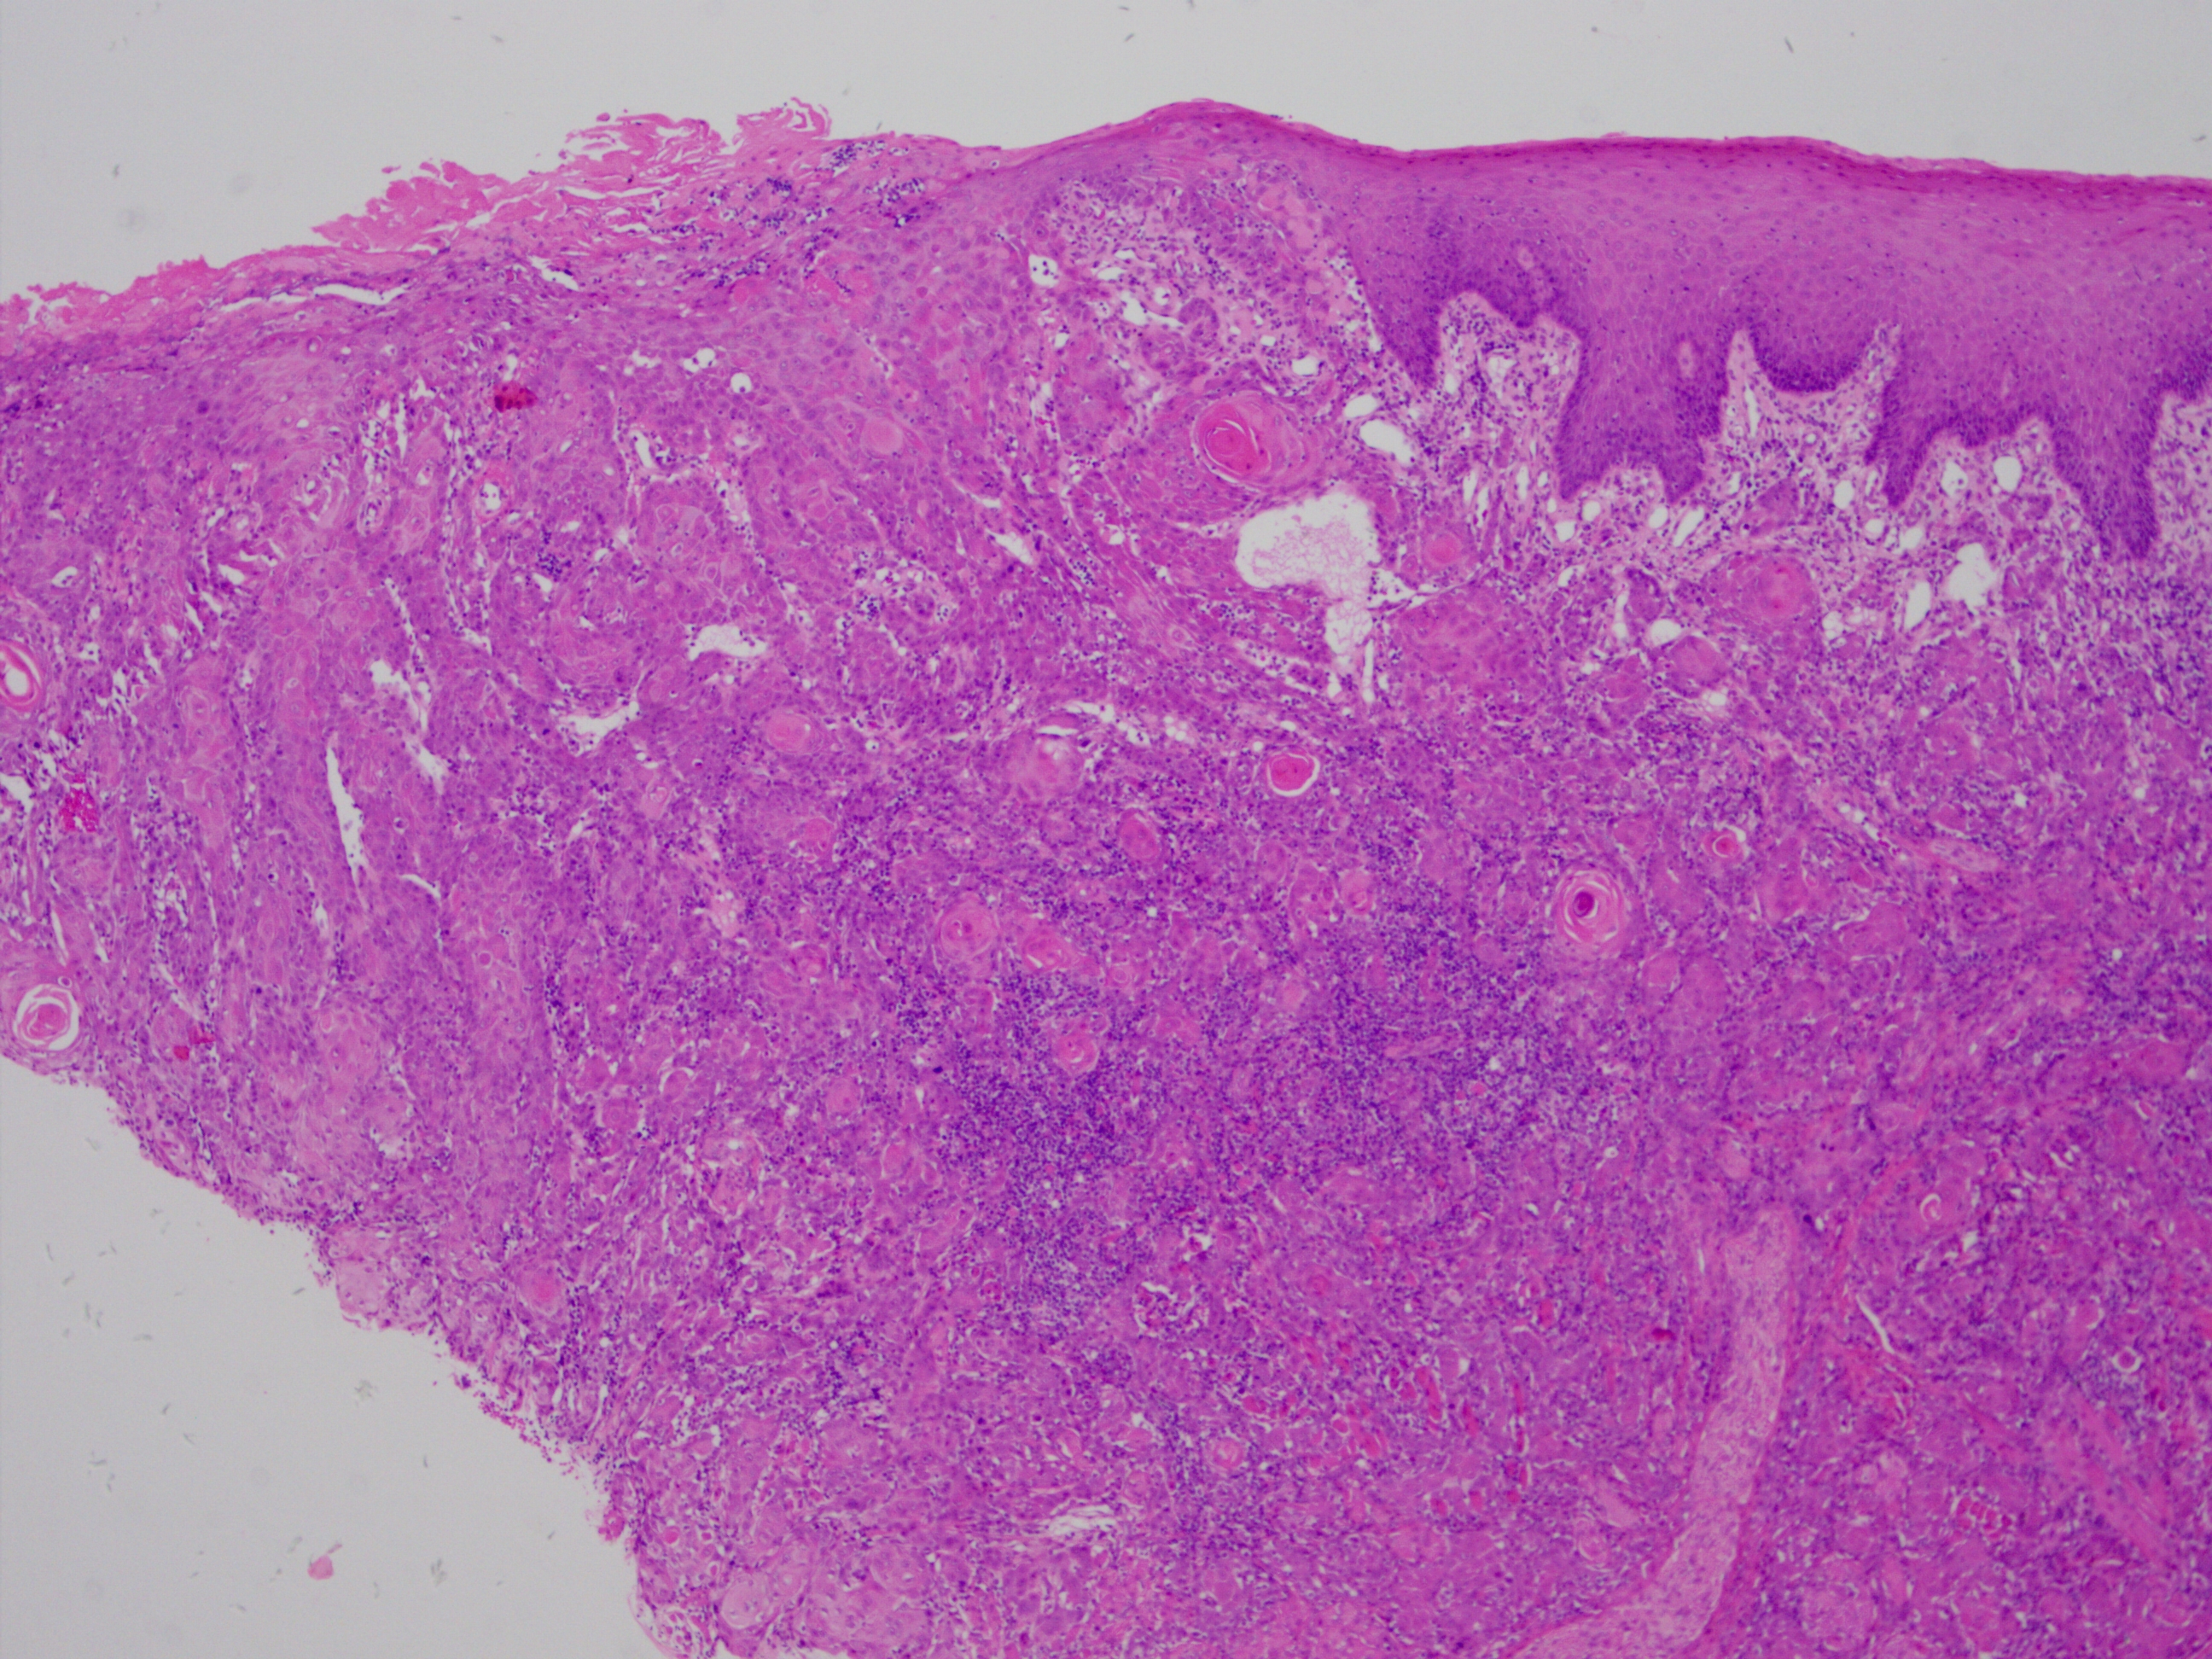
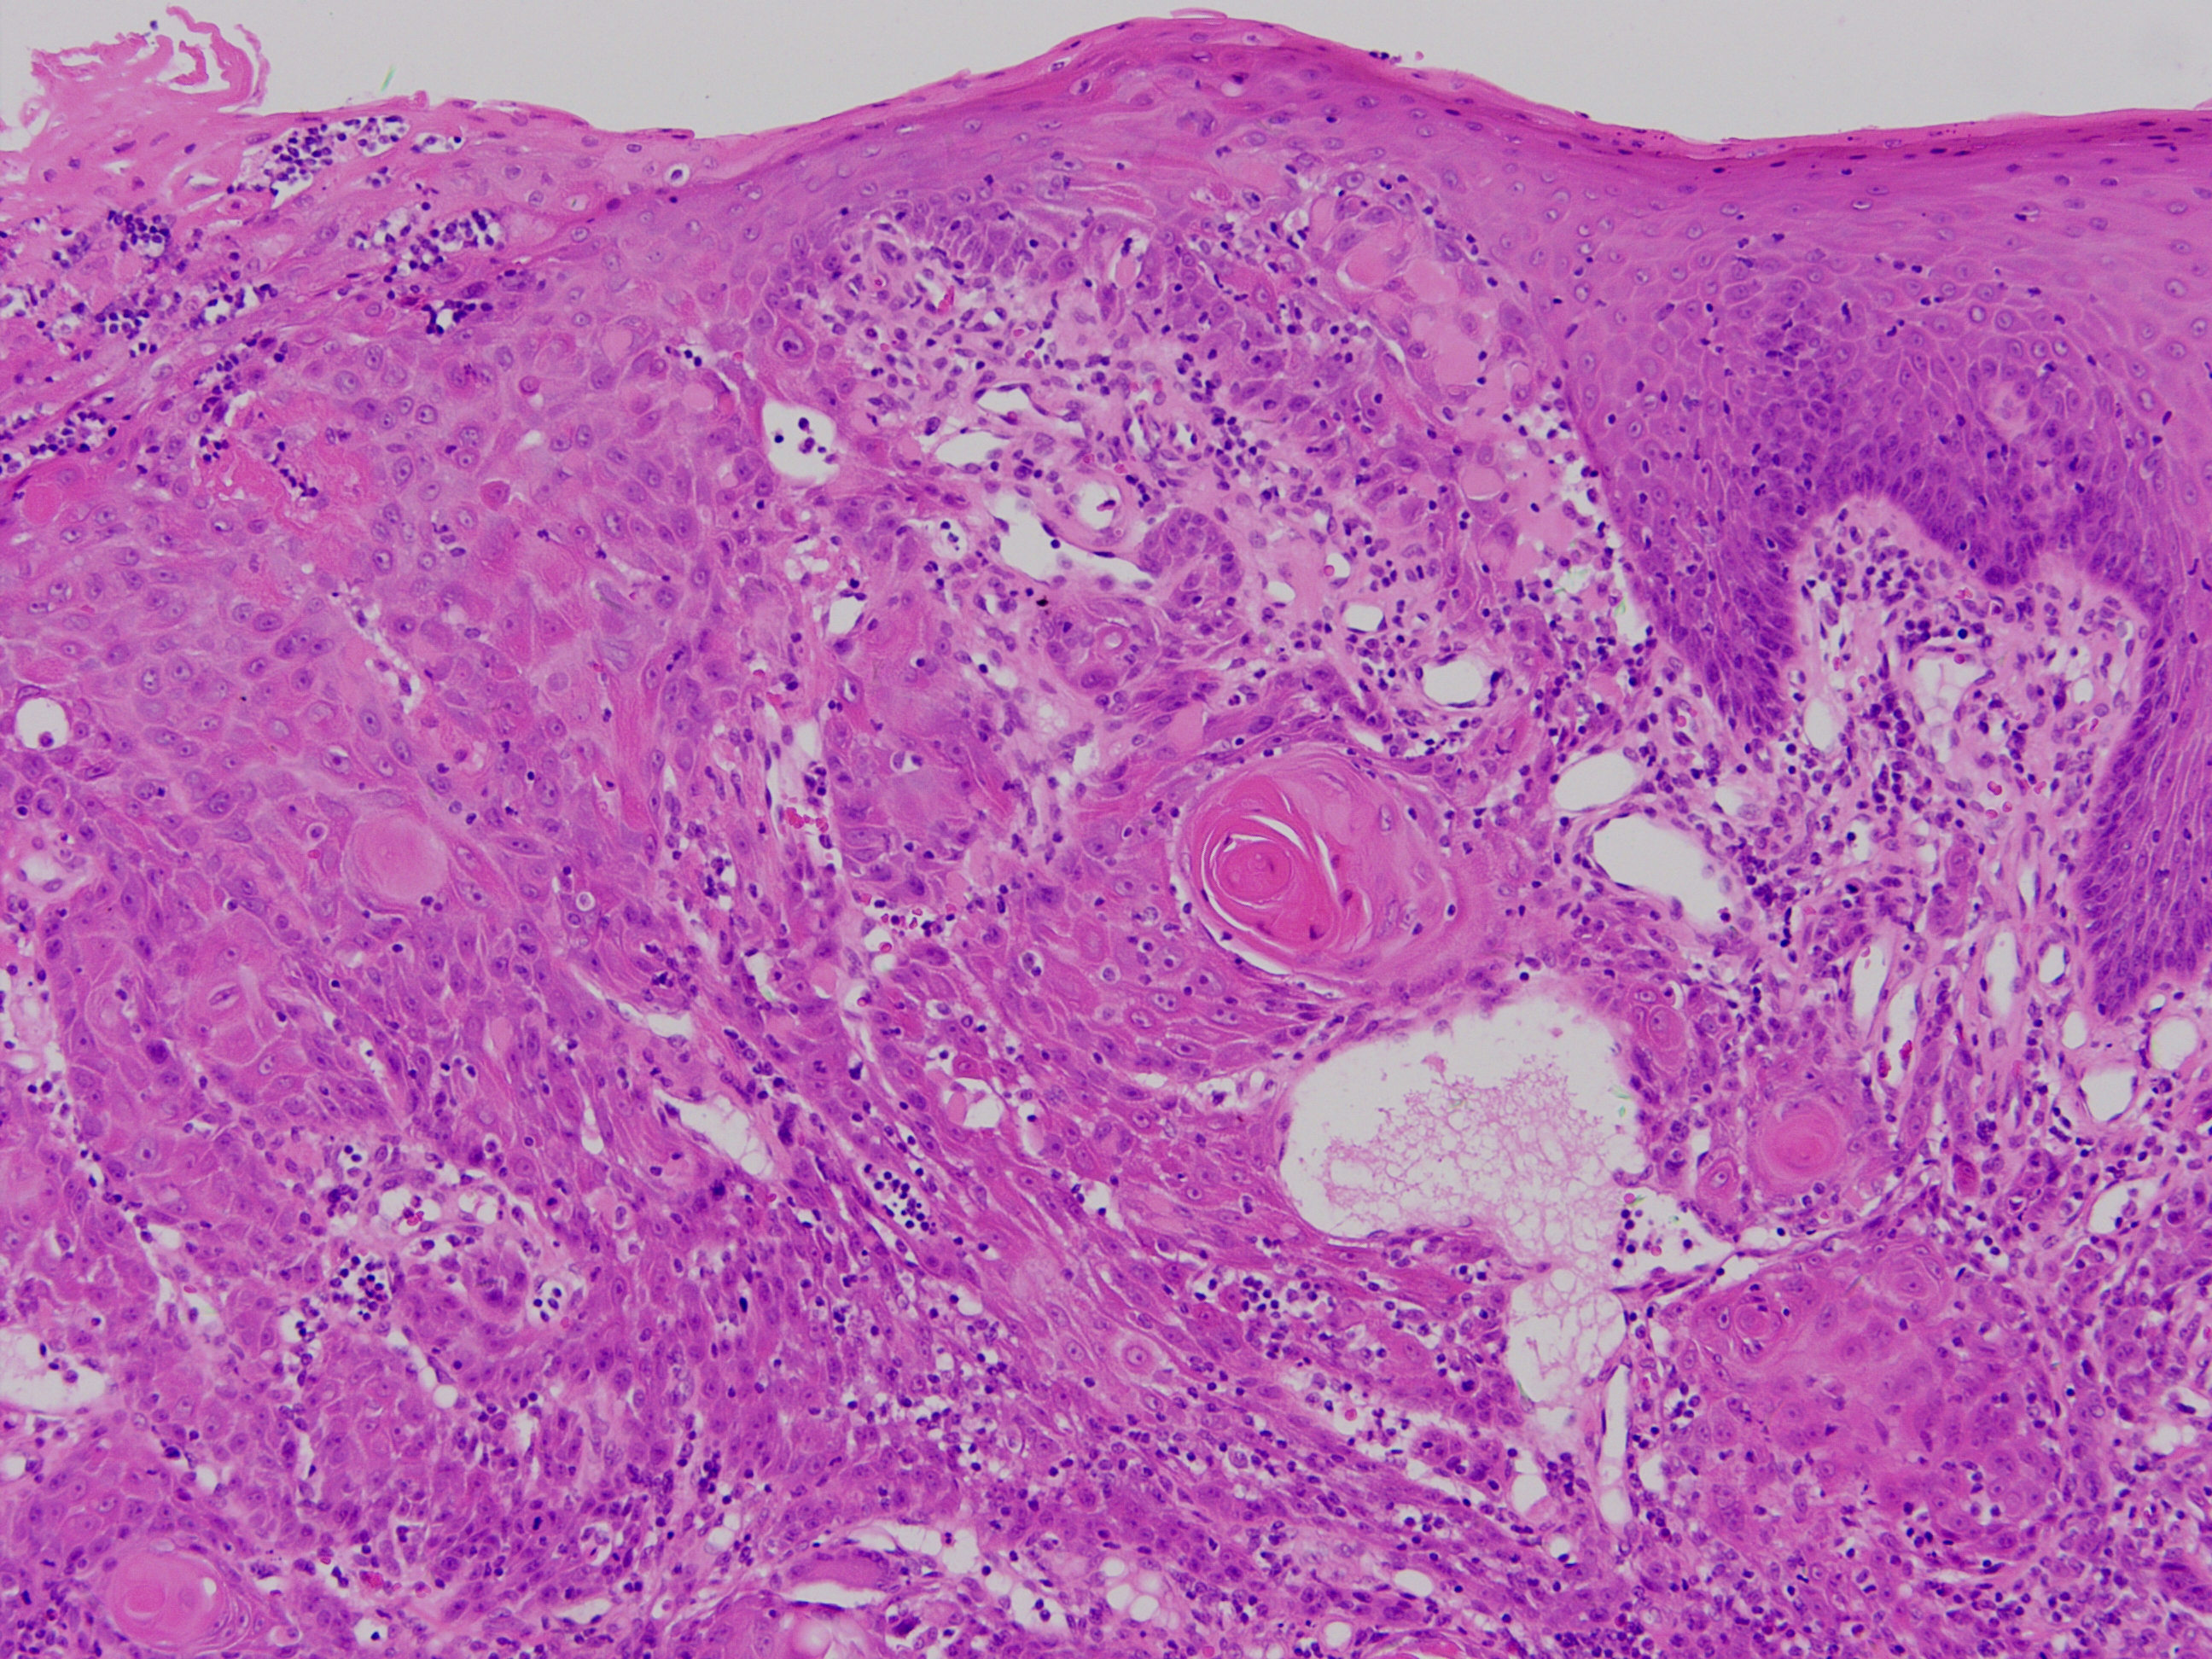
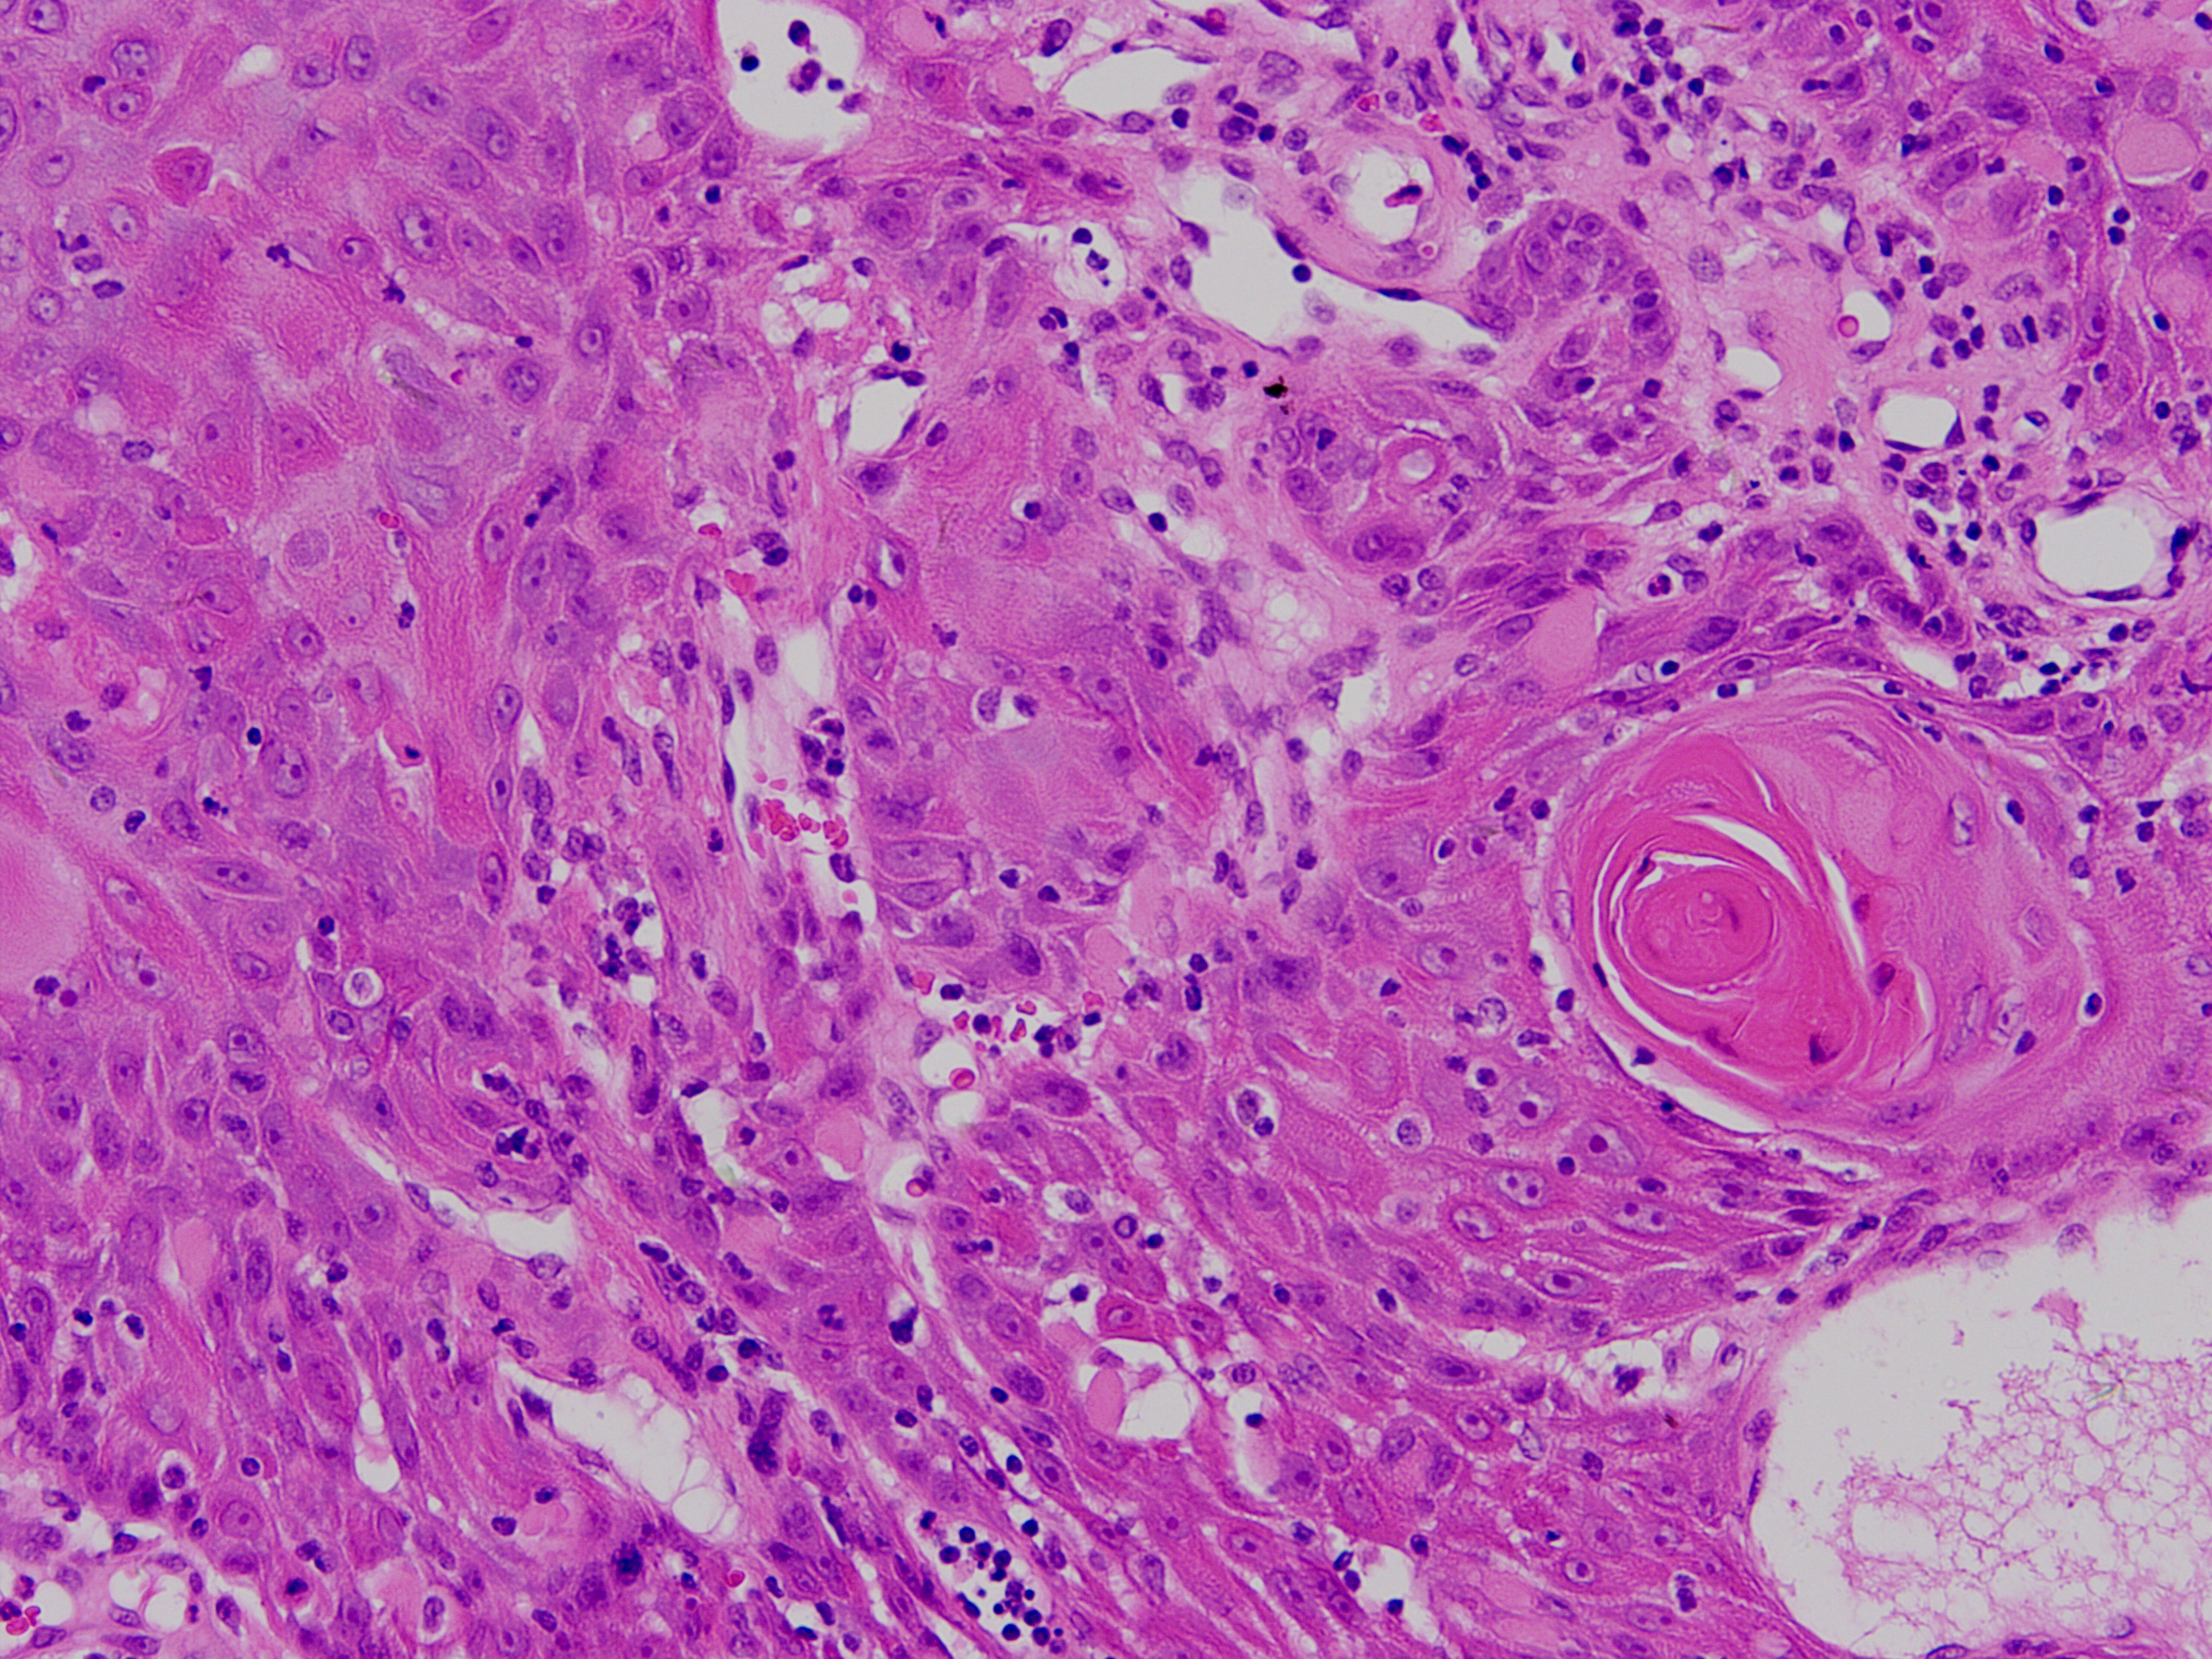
Paraffin section from the tongue, H&E: three views of one area from the tumor with objectives of 4×, 10× and 20×, in that order.
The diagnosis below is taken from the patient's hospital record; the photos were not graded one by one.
The tumor was diagnosed as oral squamous cell carcinoma, moderately differentiated.